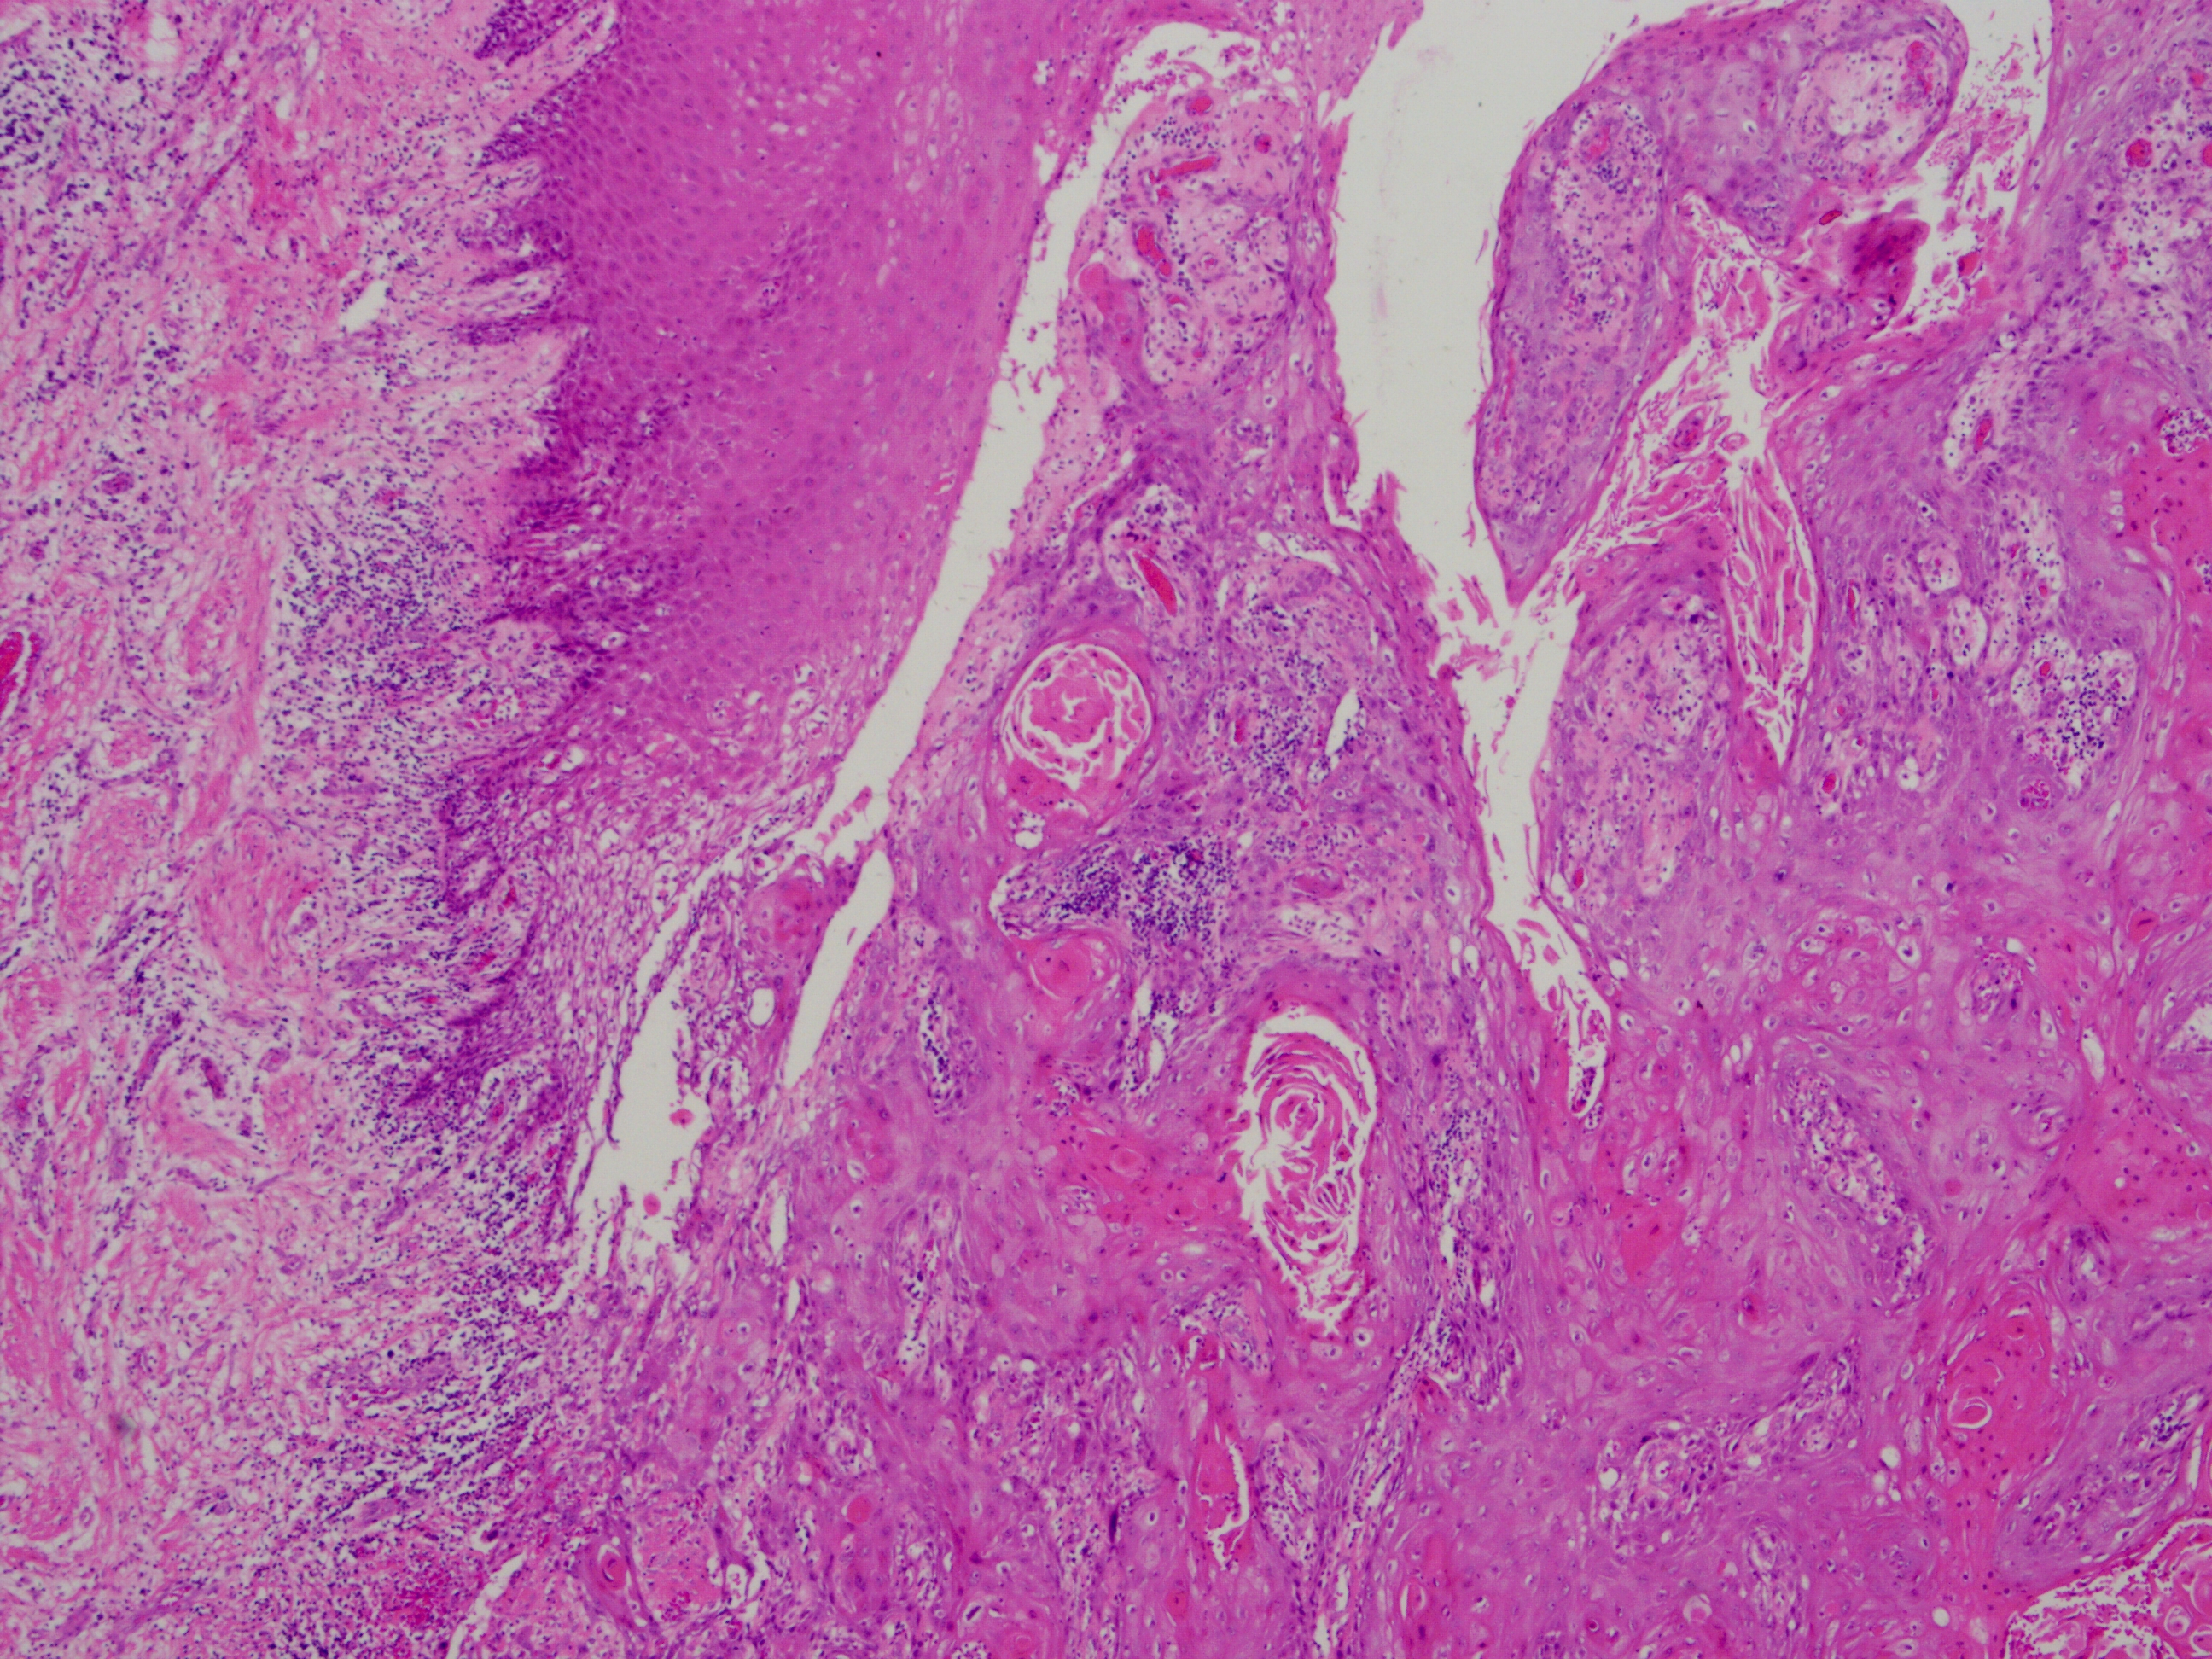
View 1: original magnification ×40.
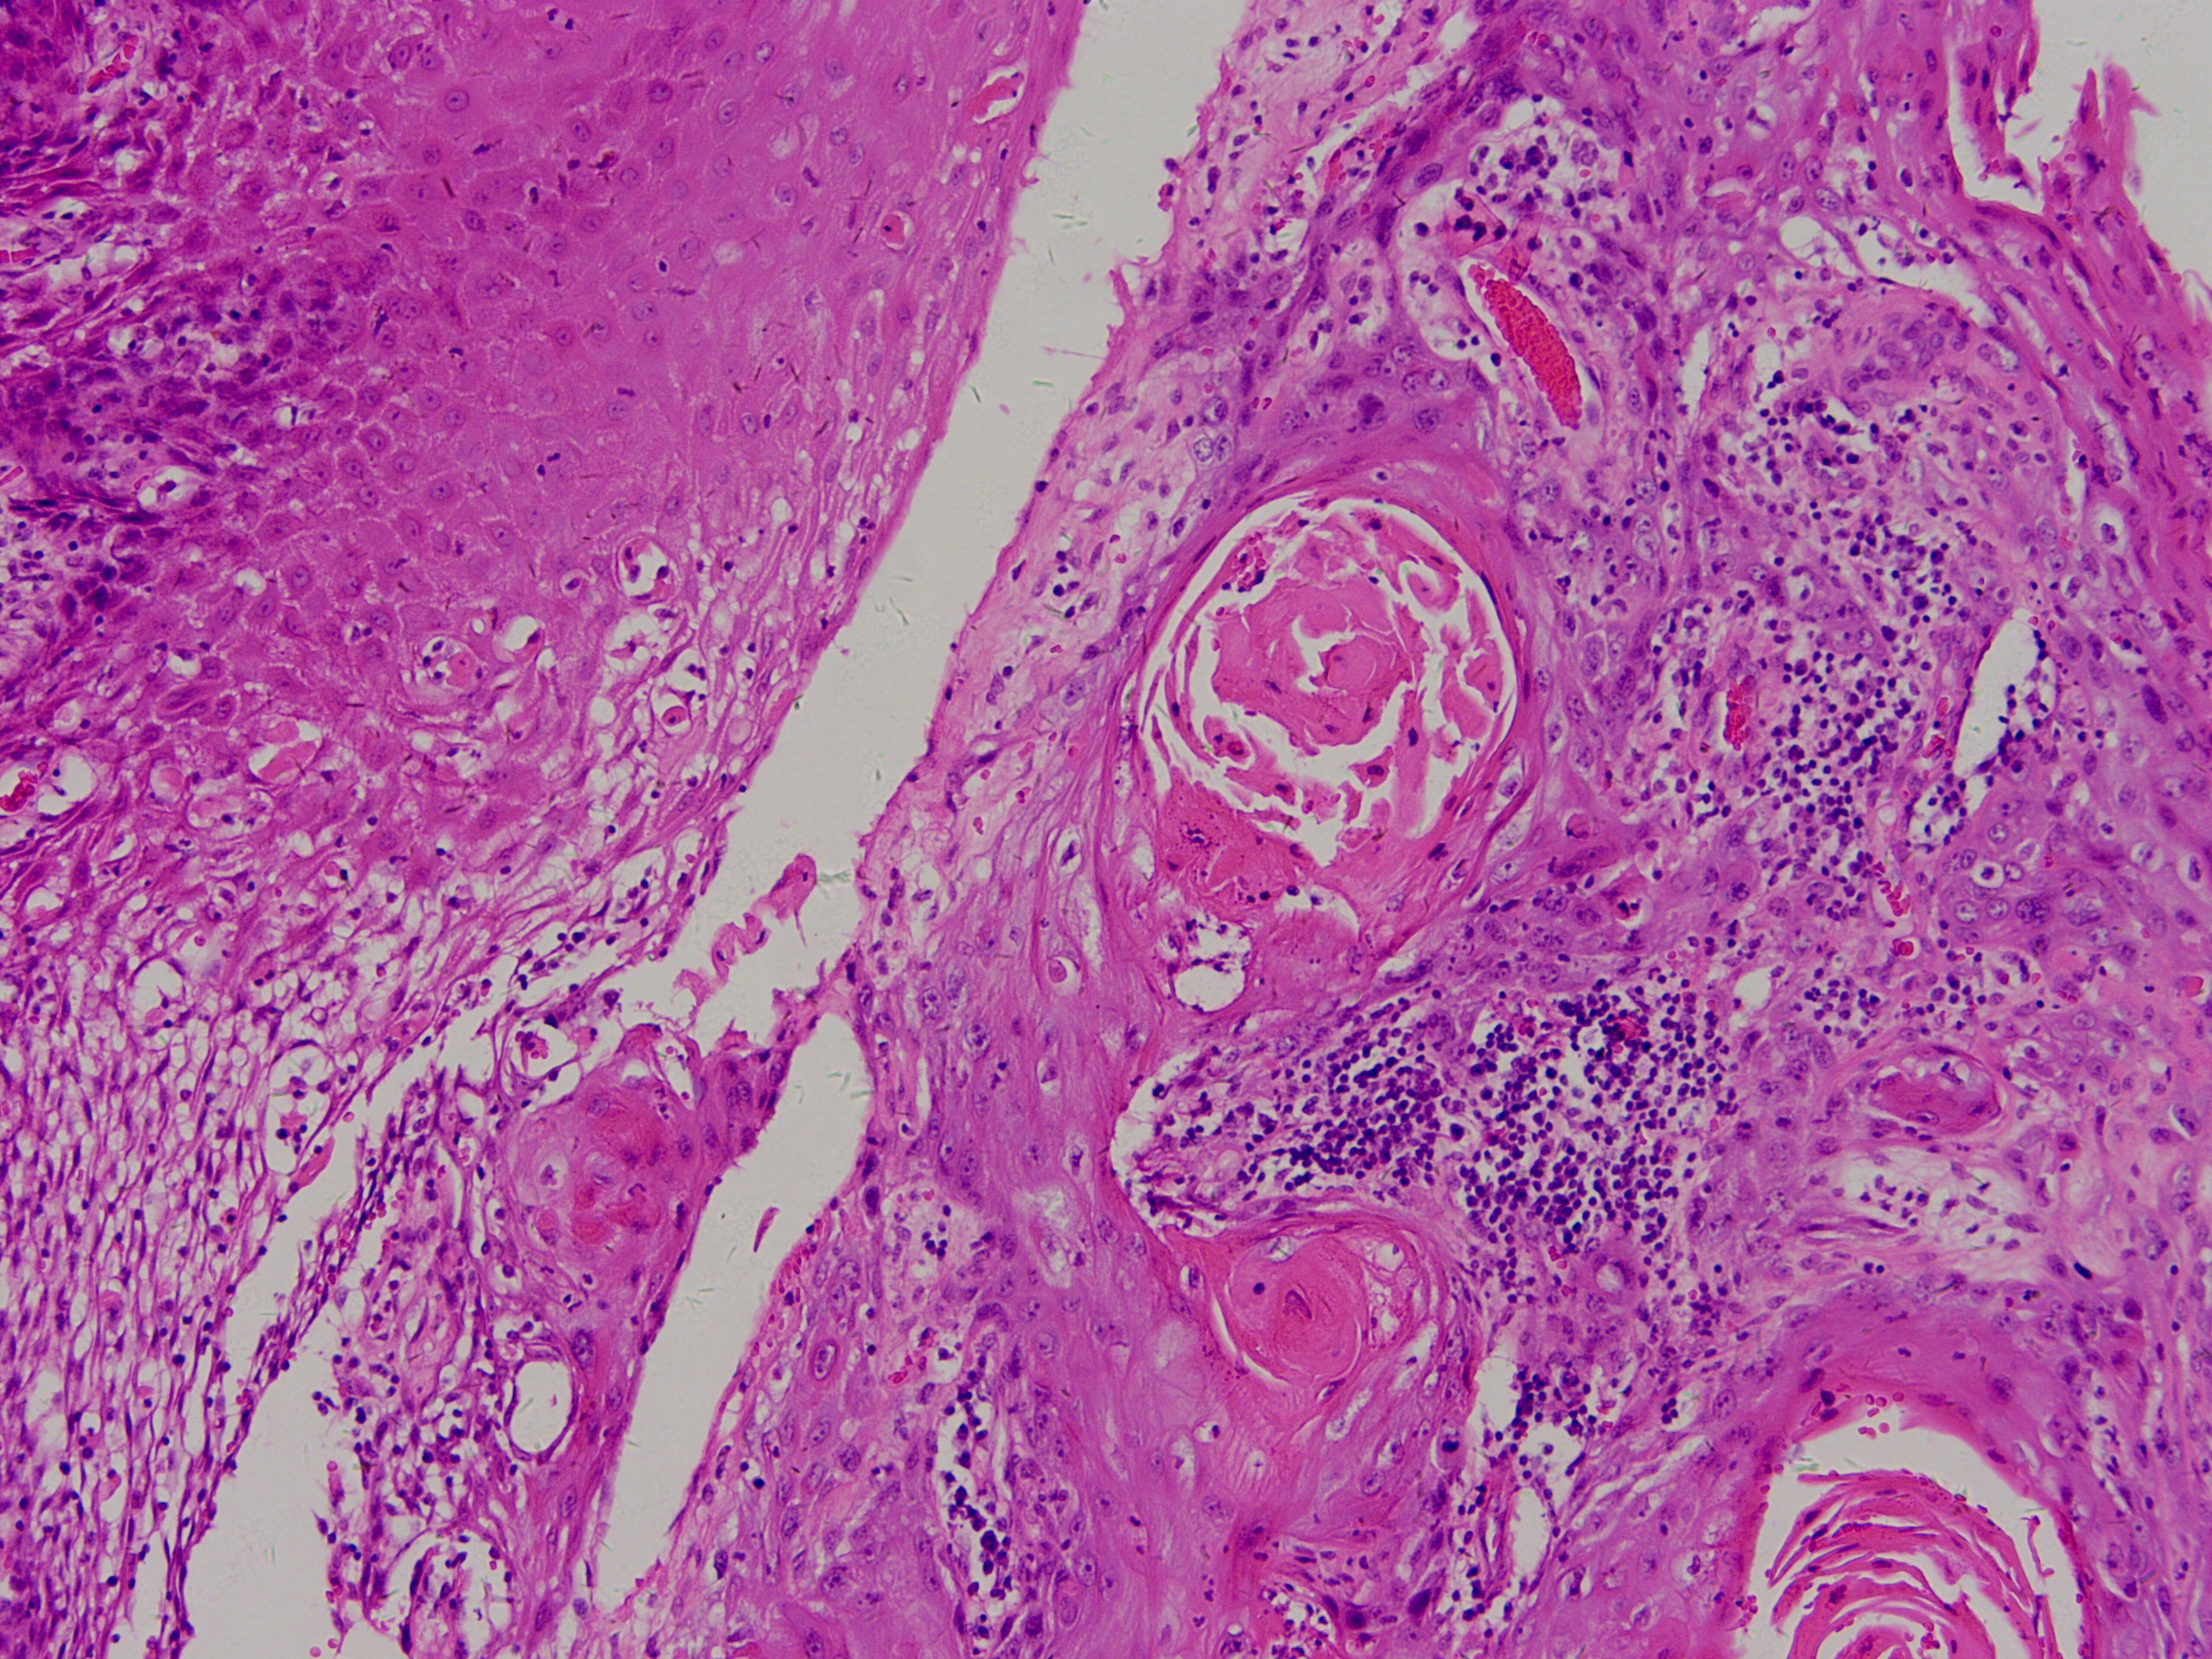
View 2: original magnification ×100.
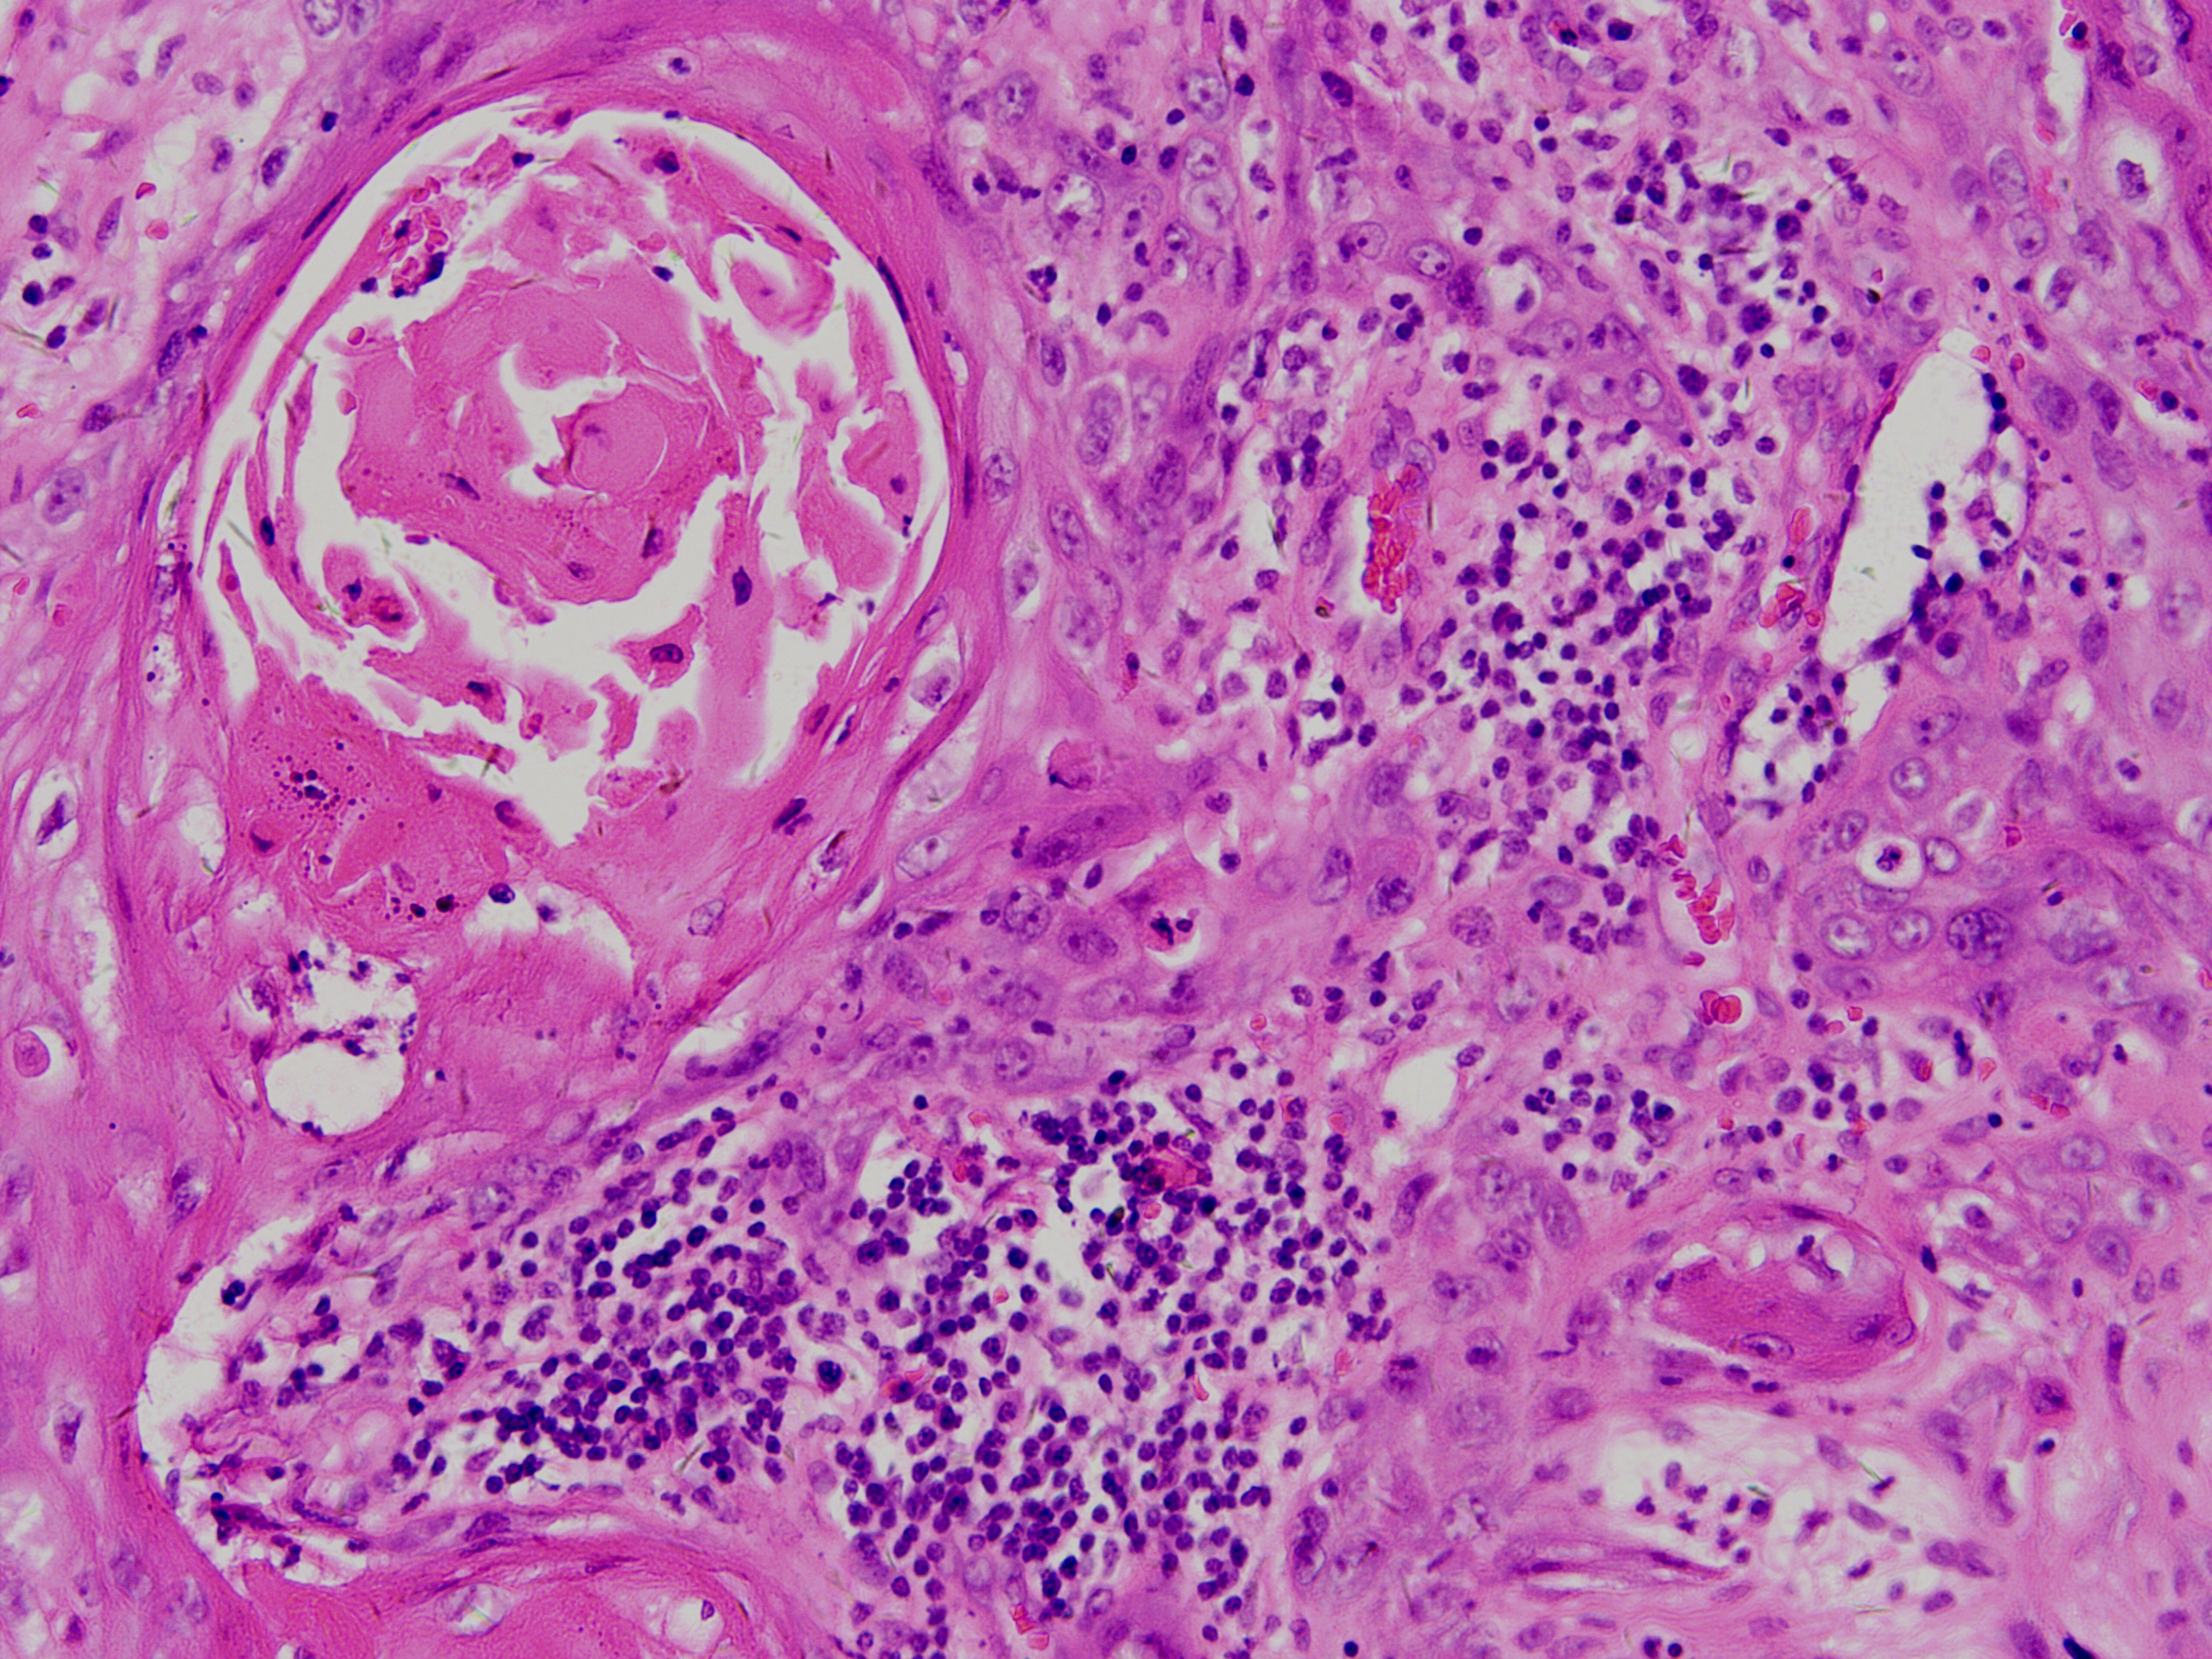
View 3: original magnification ×200.
Formalin-fixed, paraffin-embedded tissue from the oropharynx or palate, stained with H&E; three microscope photos from the lesion.
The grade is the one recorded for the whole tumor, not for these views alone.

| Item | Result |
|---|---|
| Diagnosis | squamous cell carcinoma |
| Histologic grade | well differentiated |